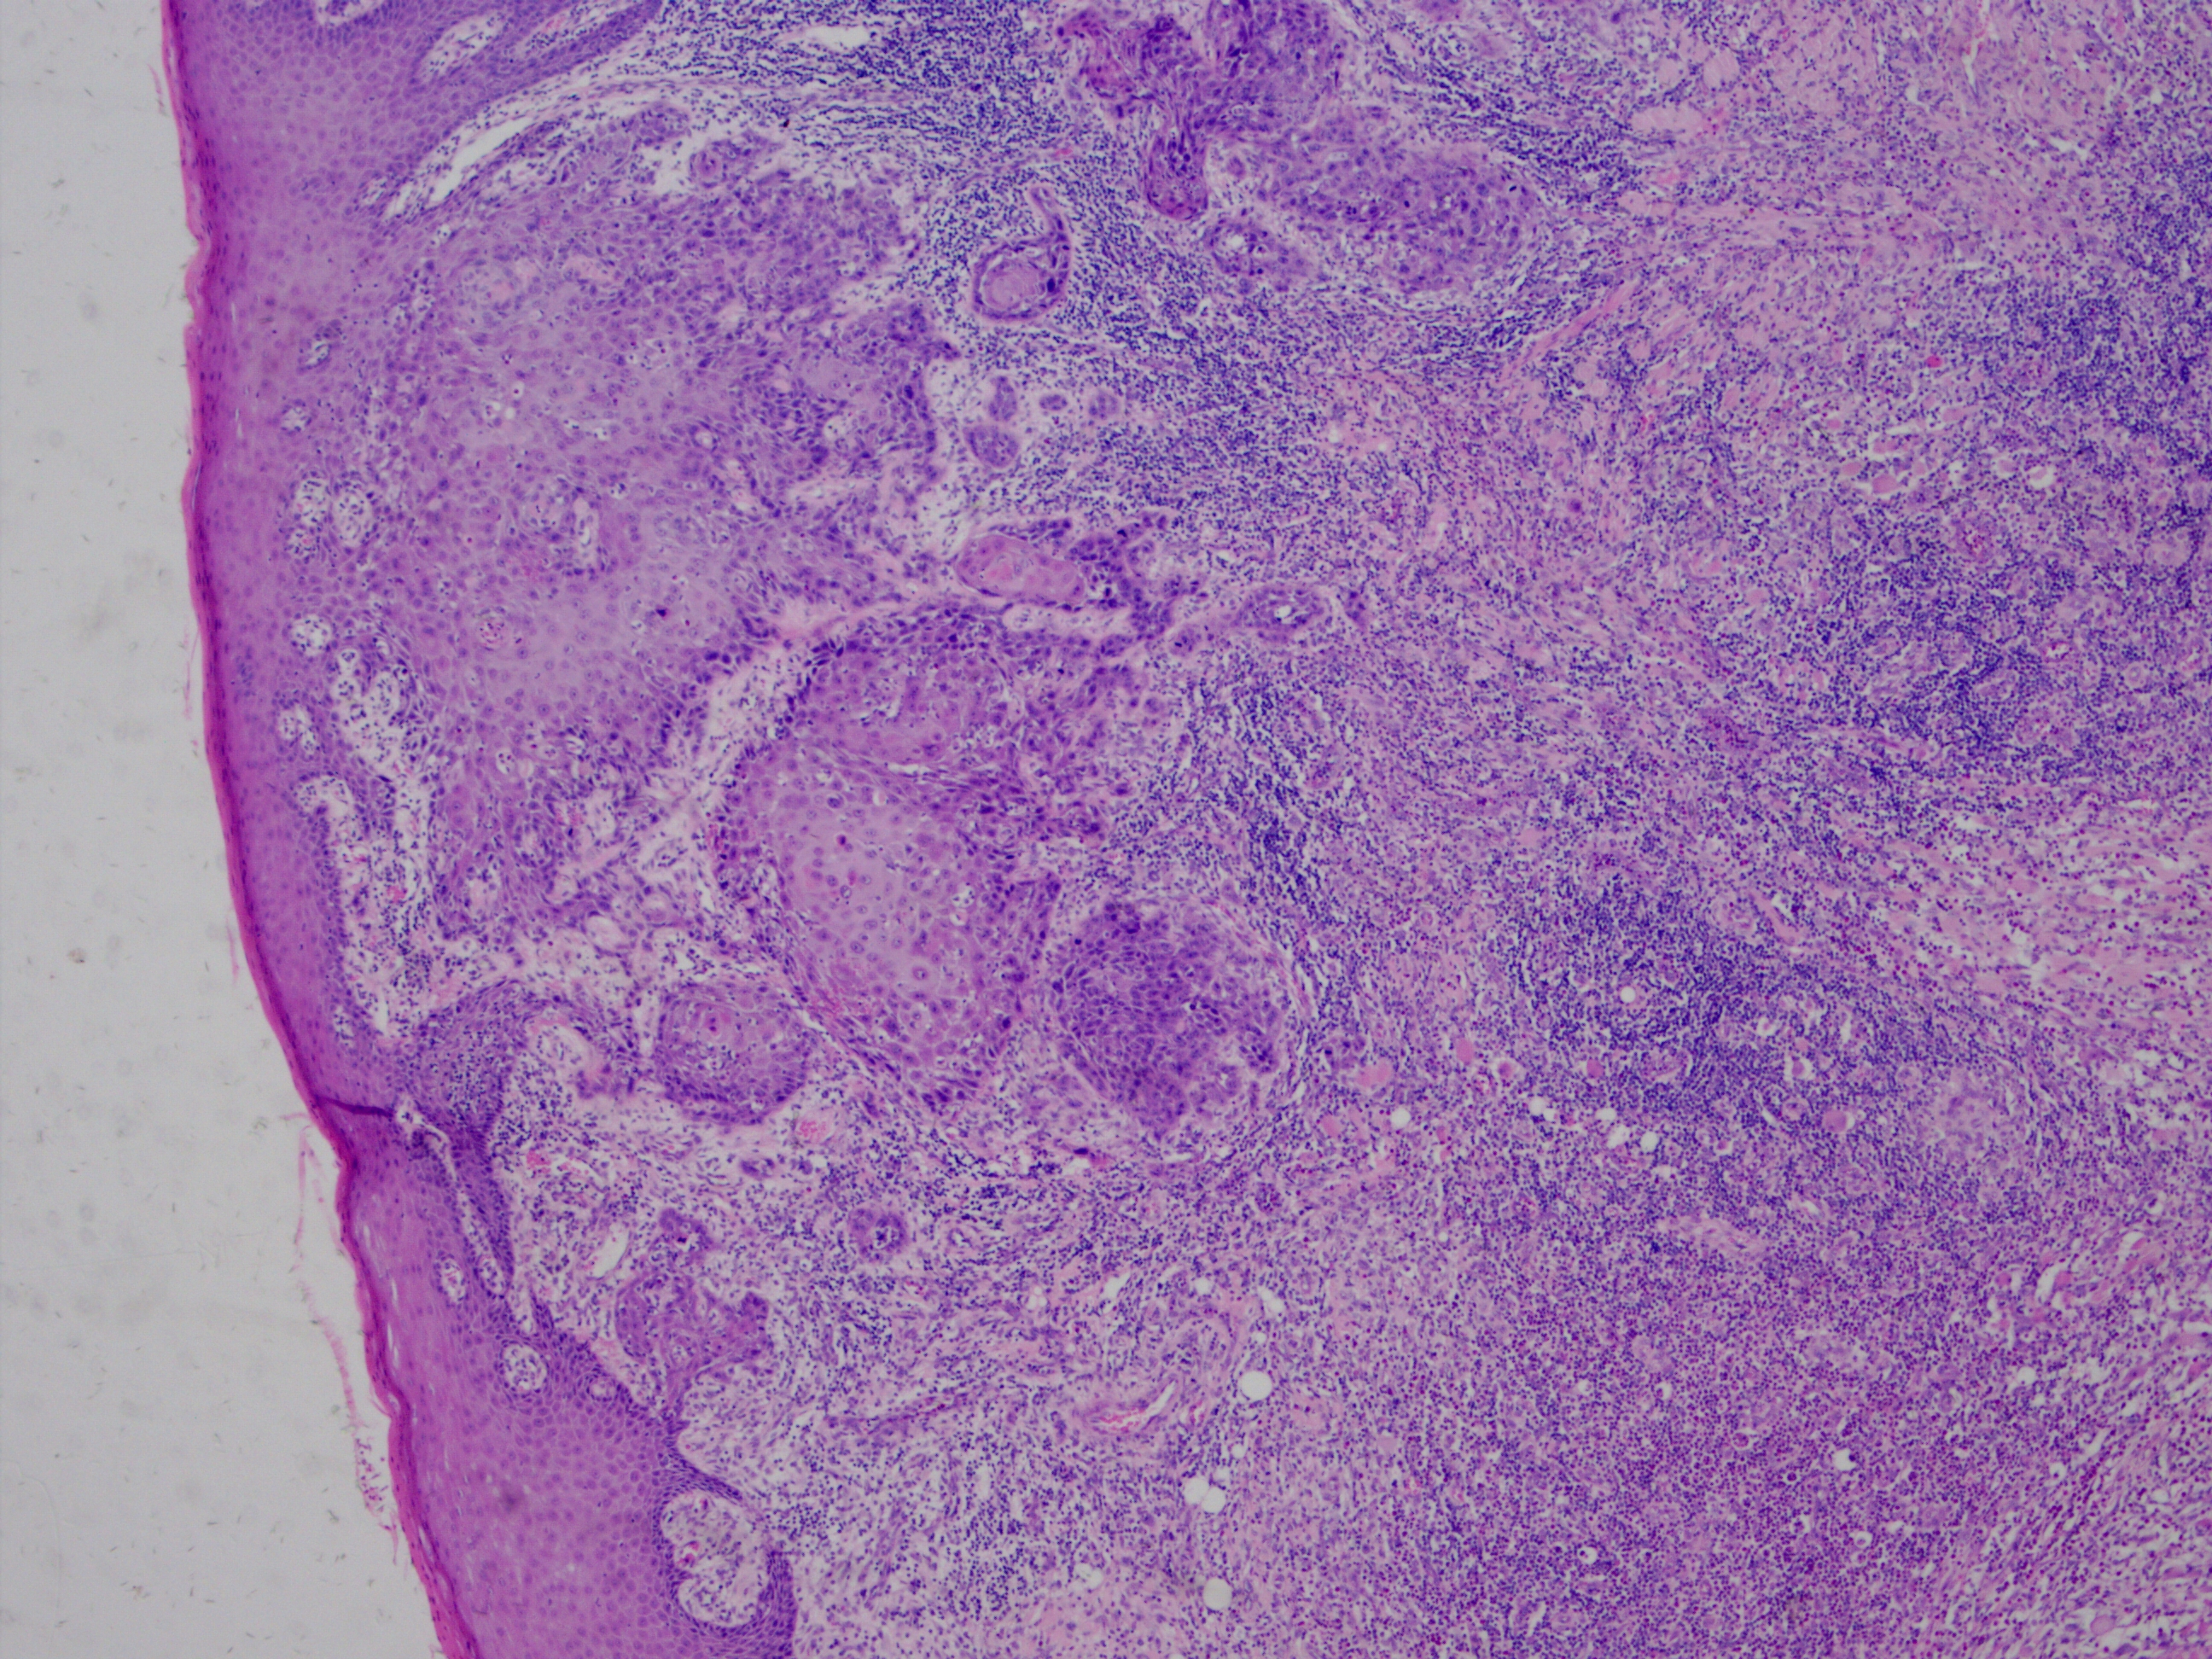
Image 1: H&E stain, original magnification ×40.
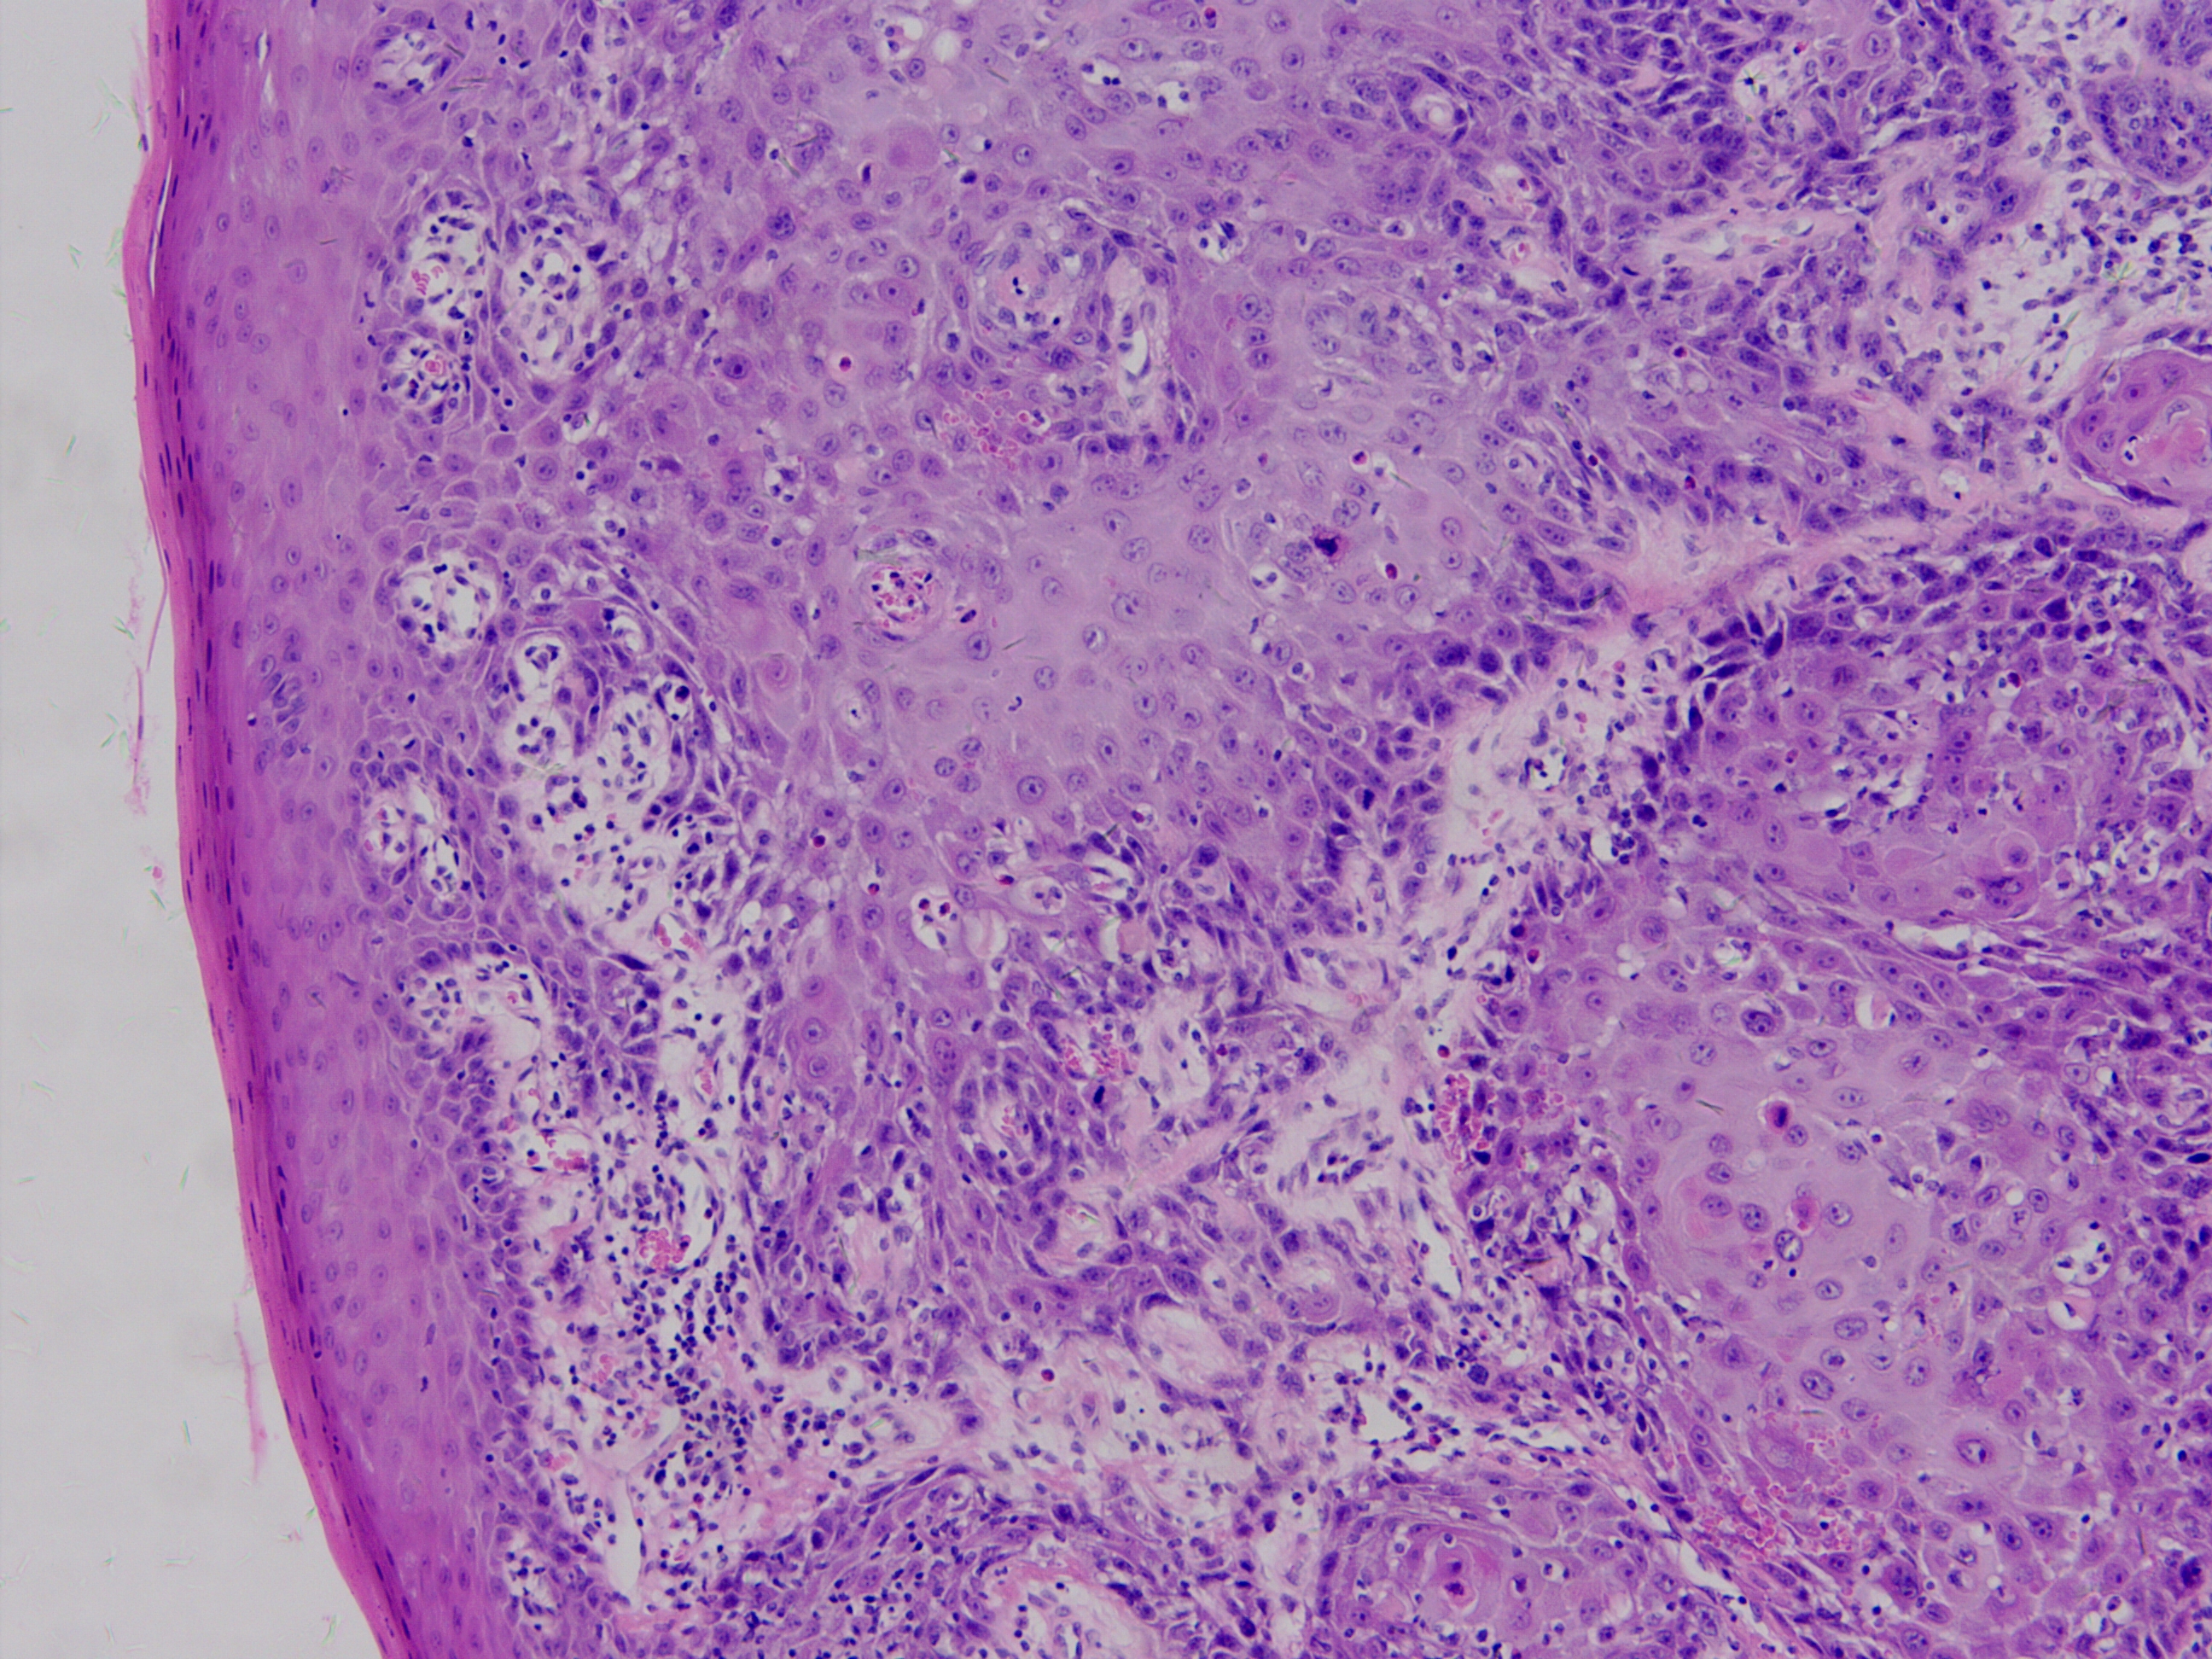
Image 2: H&E stain, original magnification ×100.
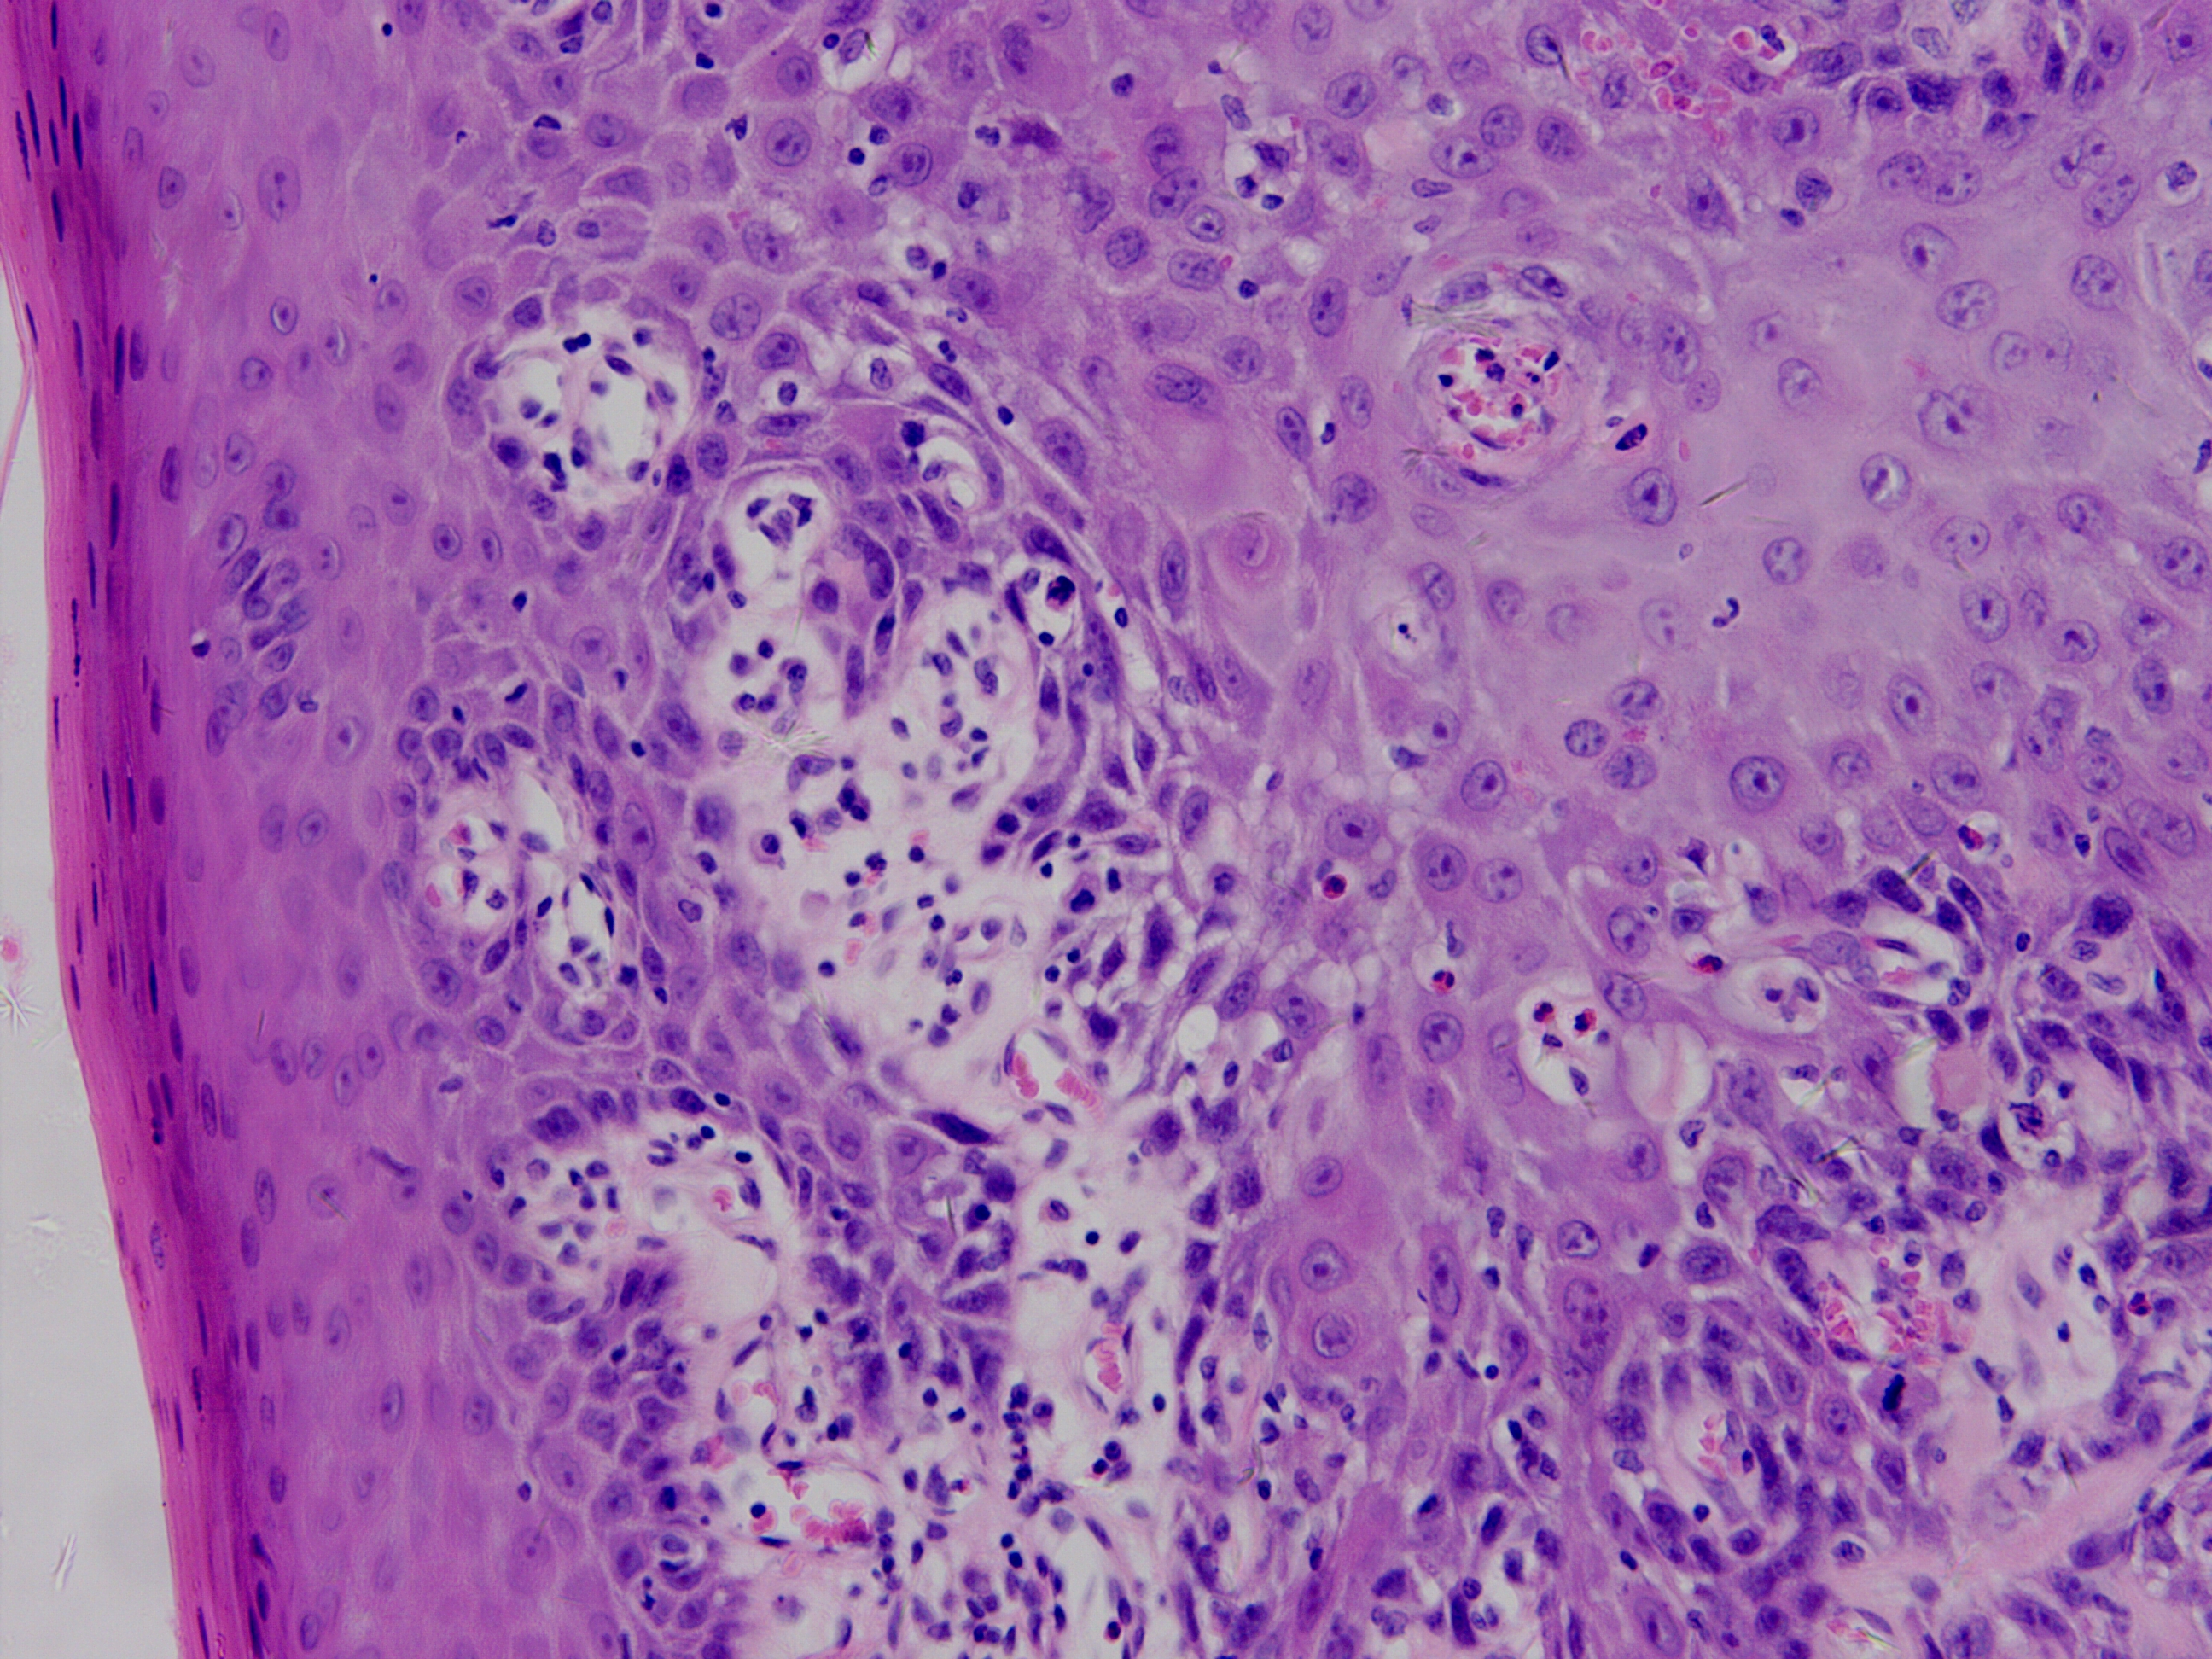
Image 3: H&E stain, original magnification ×200.
Light microscopy, hematoxylin and eosin stain, tissue from the tongue. In view is the tumor.
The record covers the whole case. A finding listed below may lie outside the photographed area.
The tumor was diagnosed as squamous cell carcinoma (SCC), moderately differentiated. The record does not list perineural invasion (PNI), vascular invasion or regional lymph node metastasis. The surgical margin was recorded as negative.